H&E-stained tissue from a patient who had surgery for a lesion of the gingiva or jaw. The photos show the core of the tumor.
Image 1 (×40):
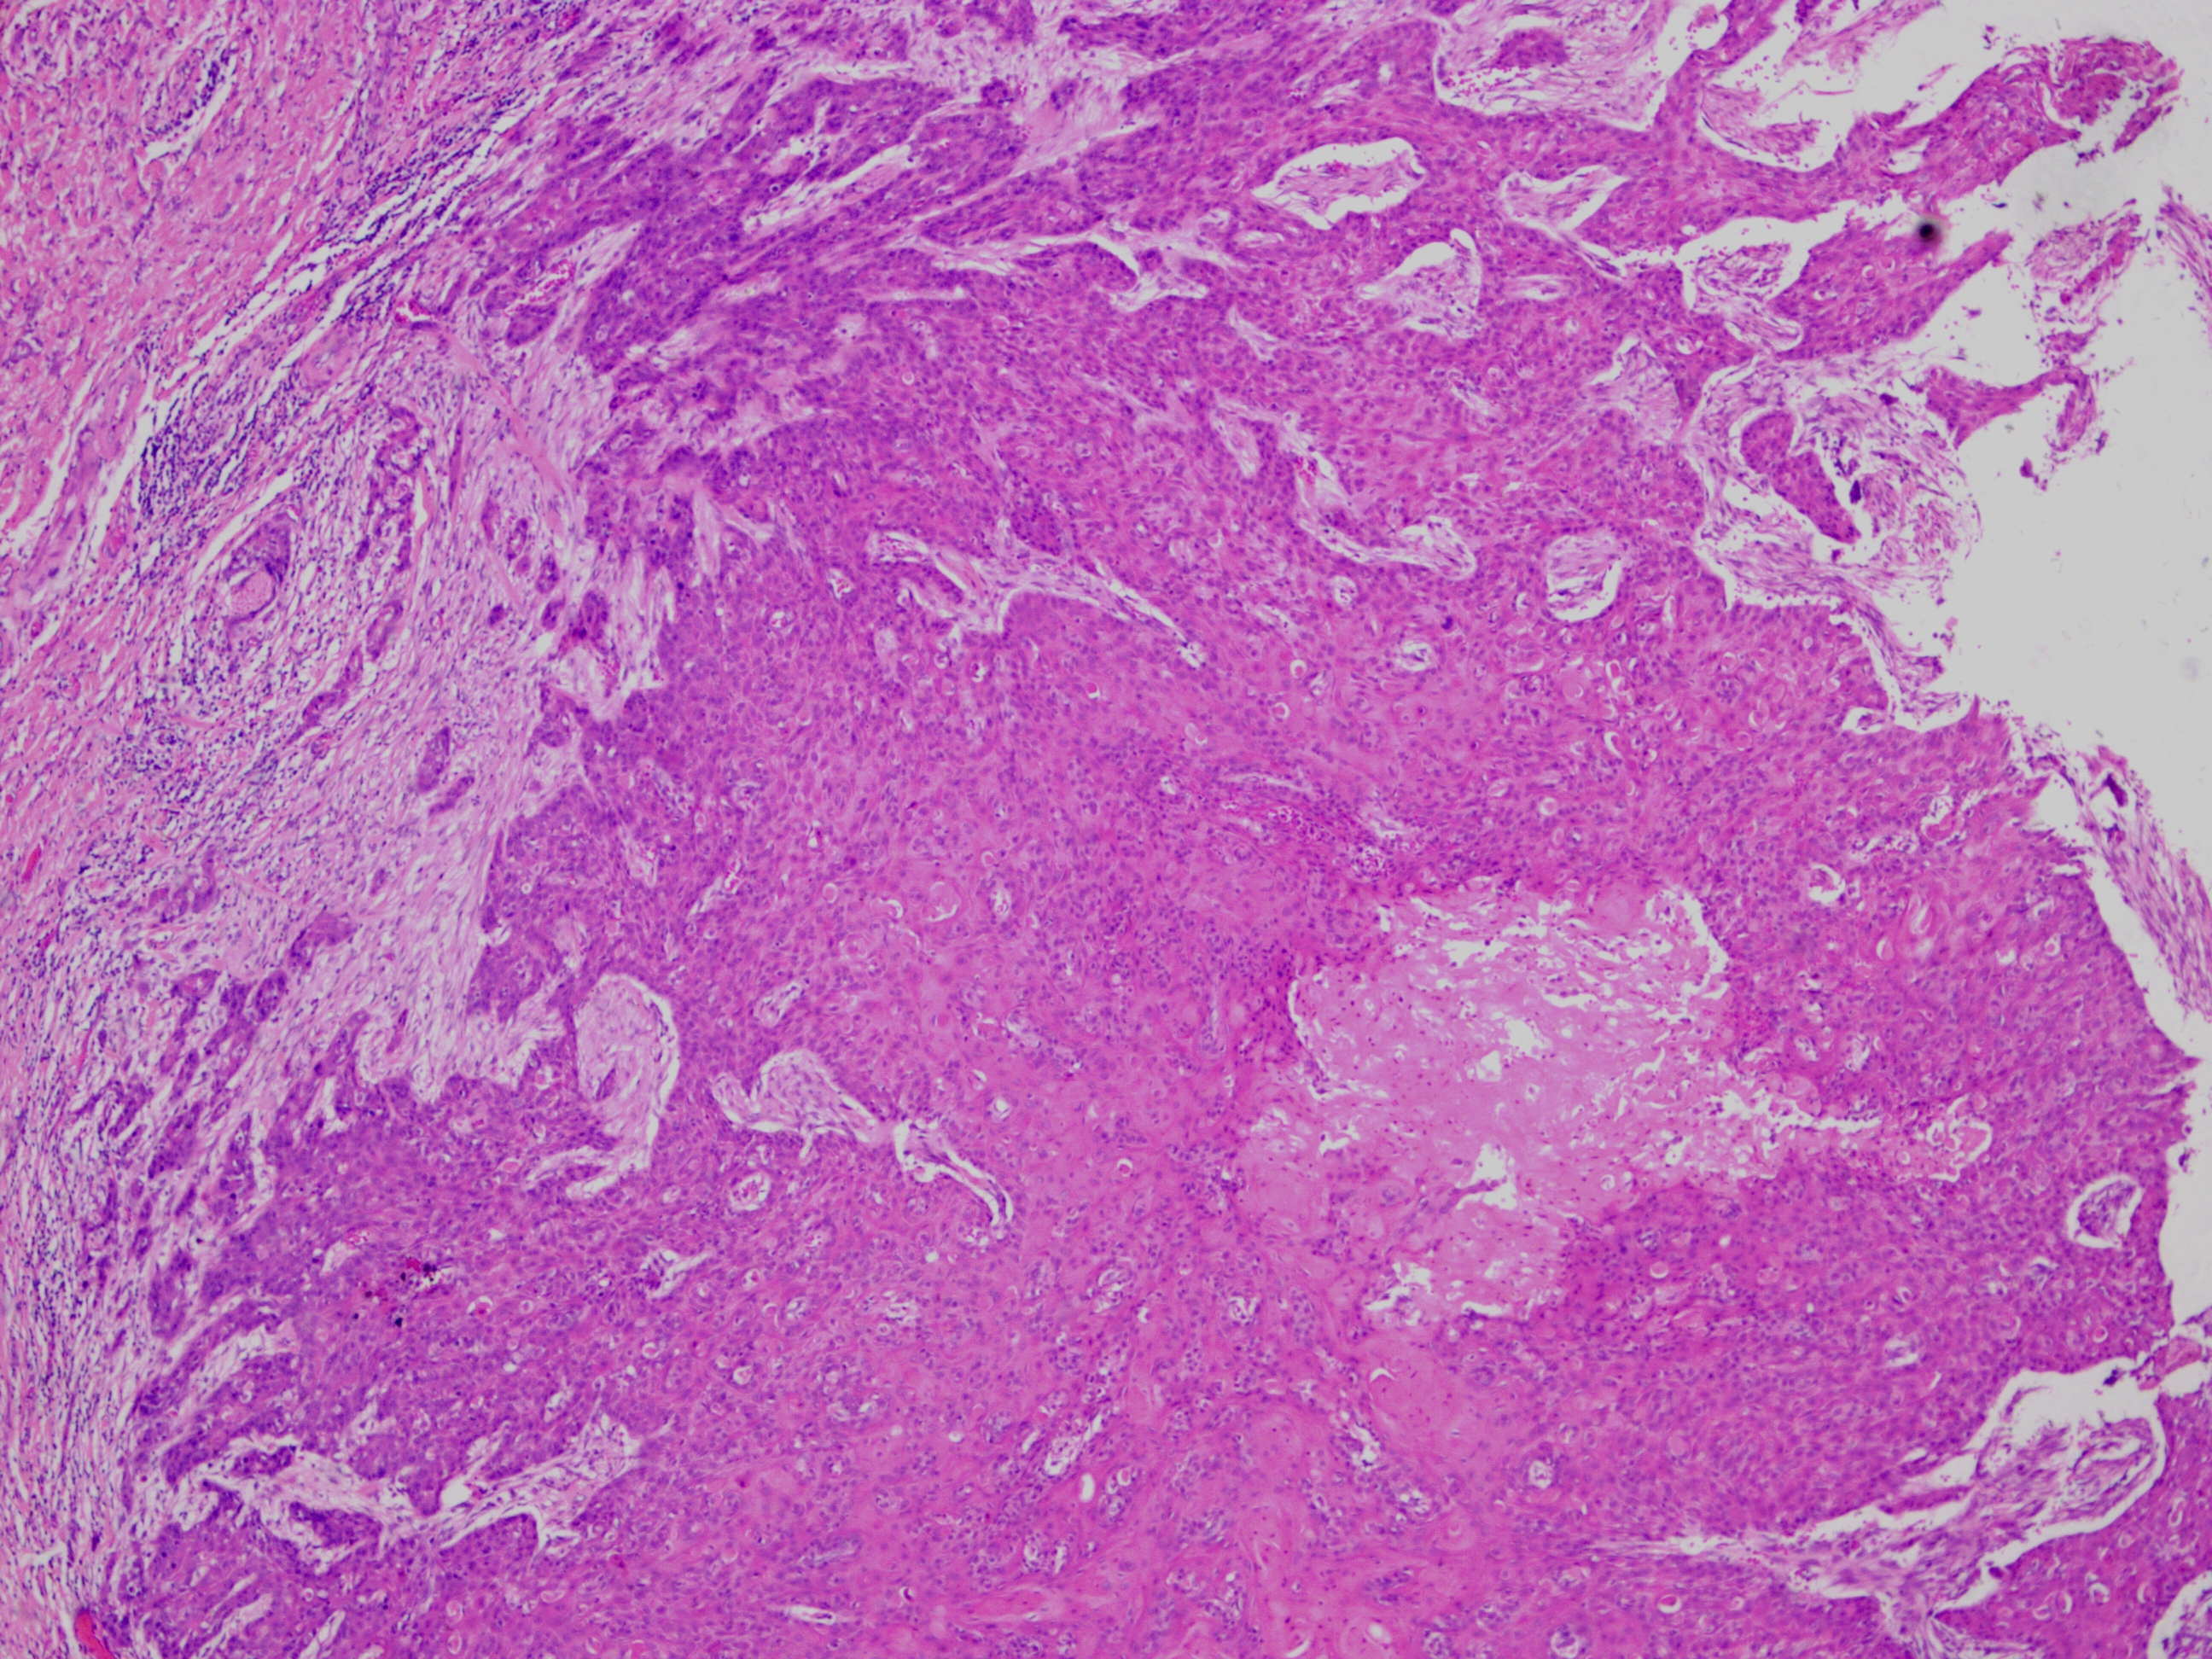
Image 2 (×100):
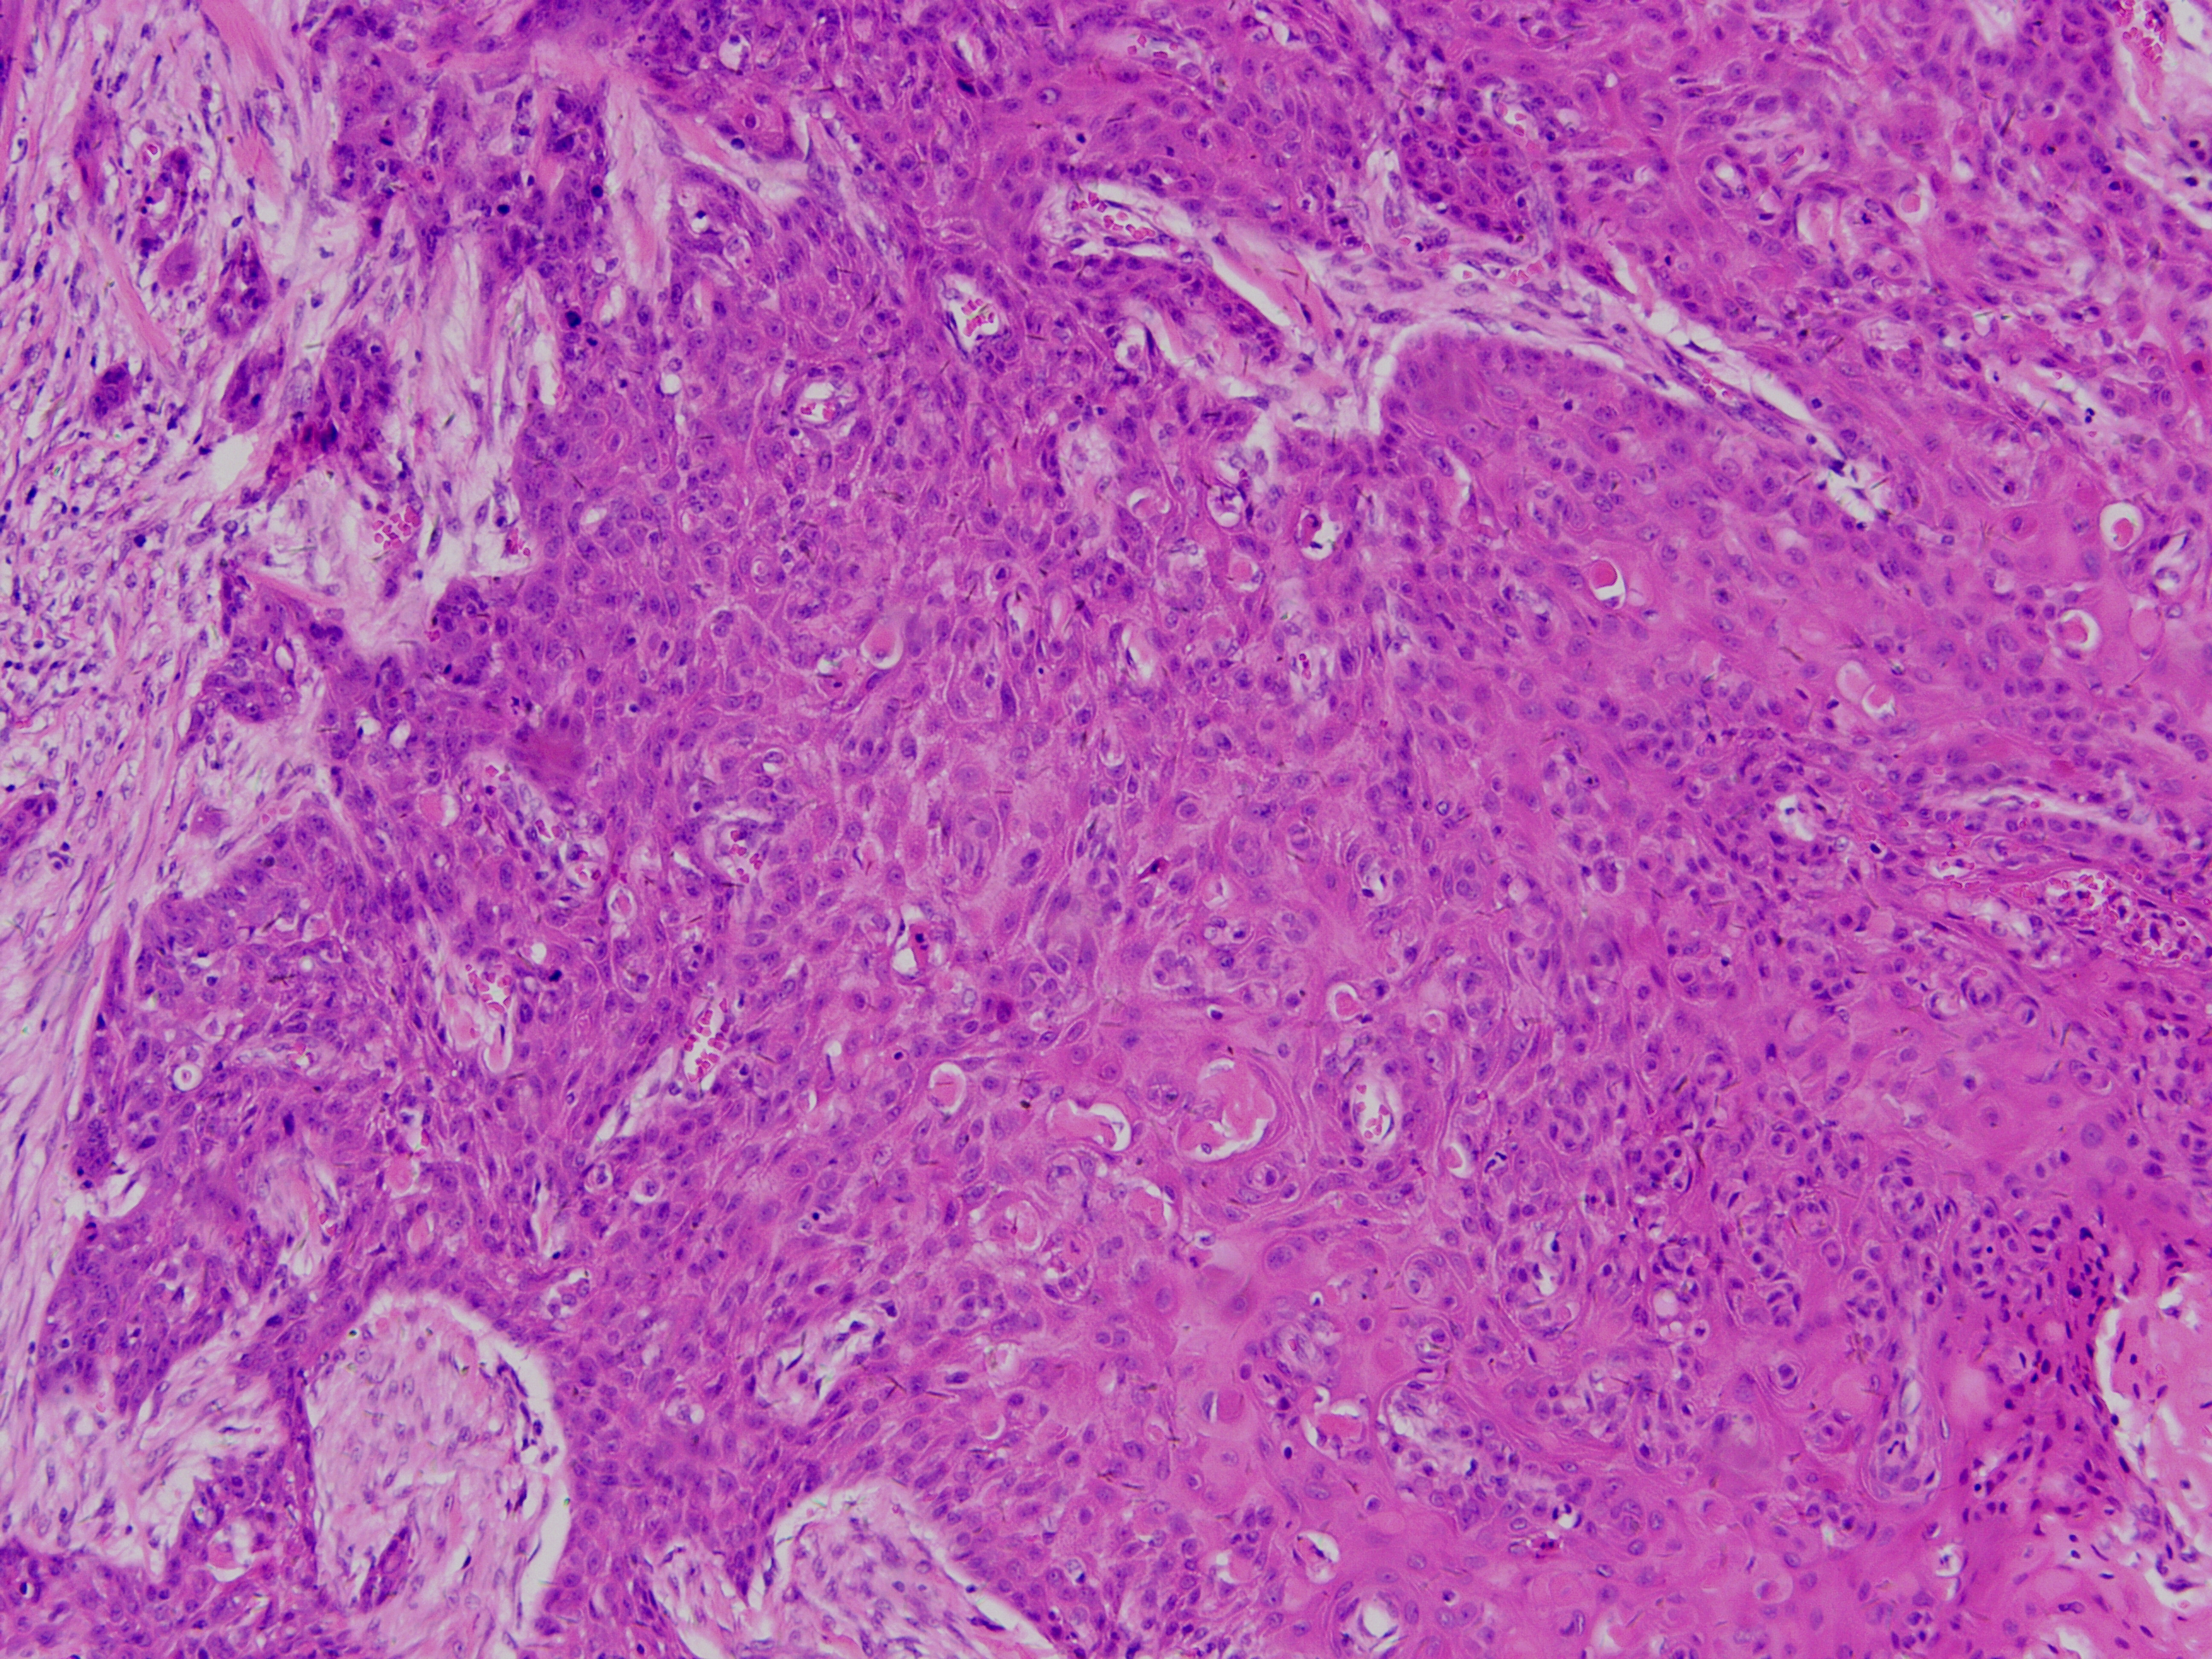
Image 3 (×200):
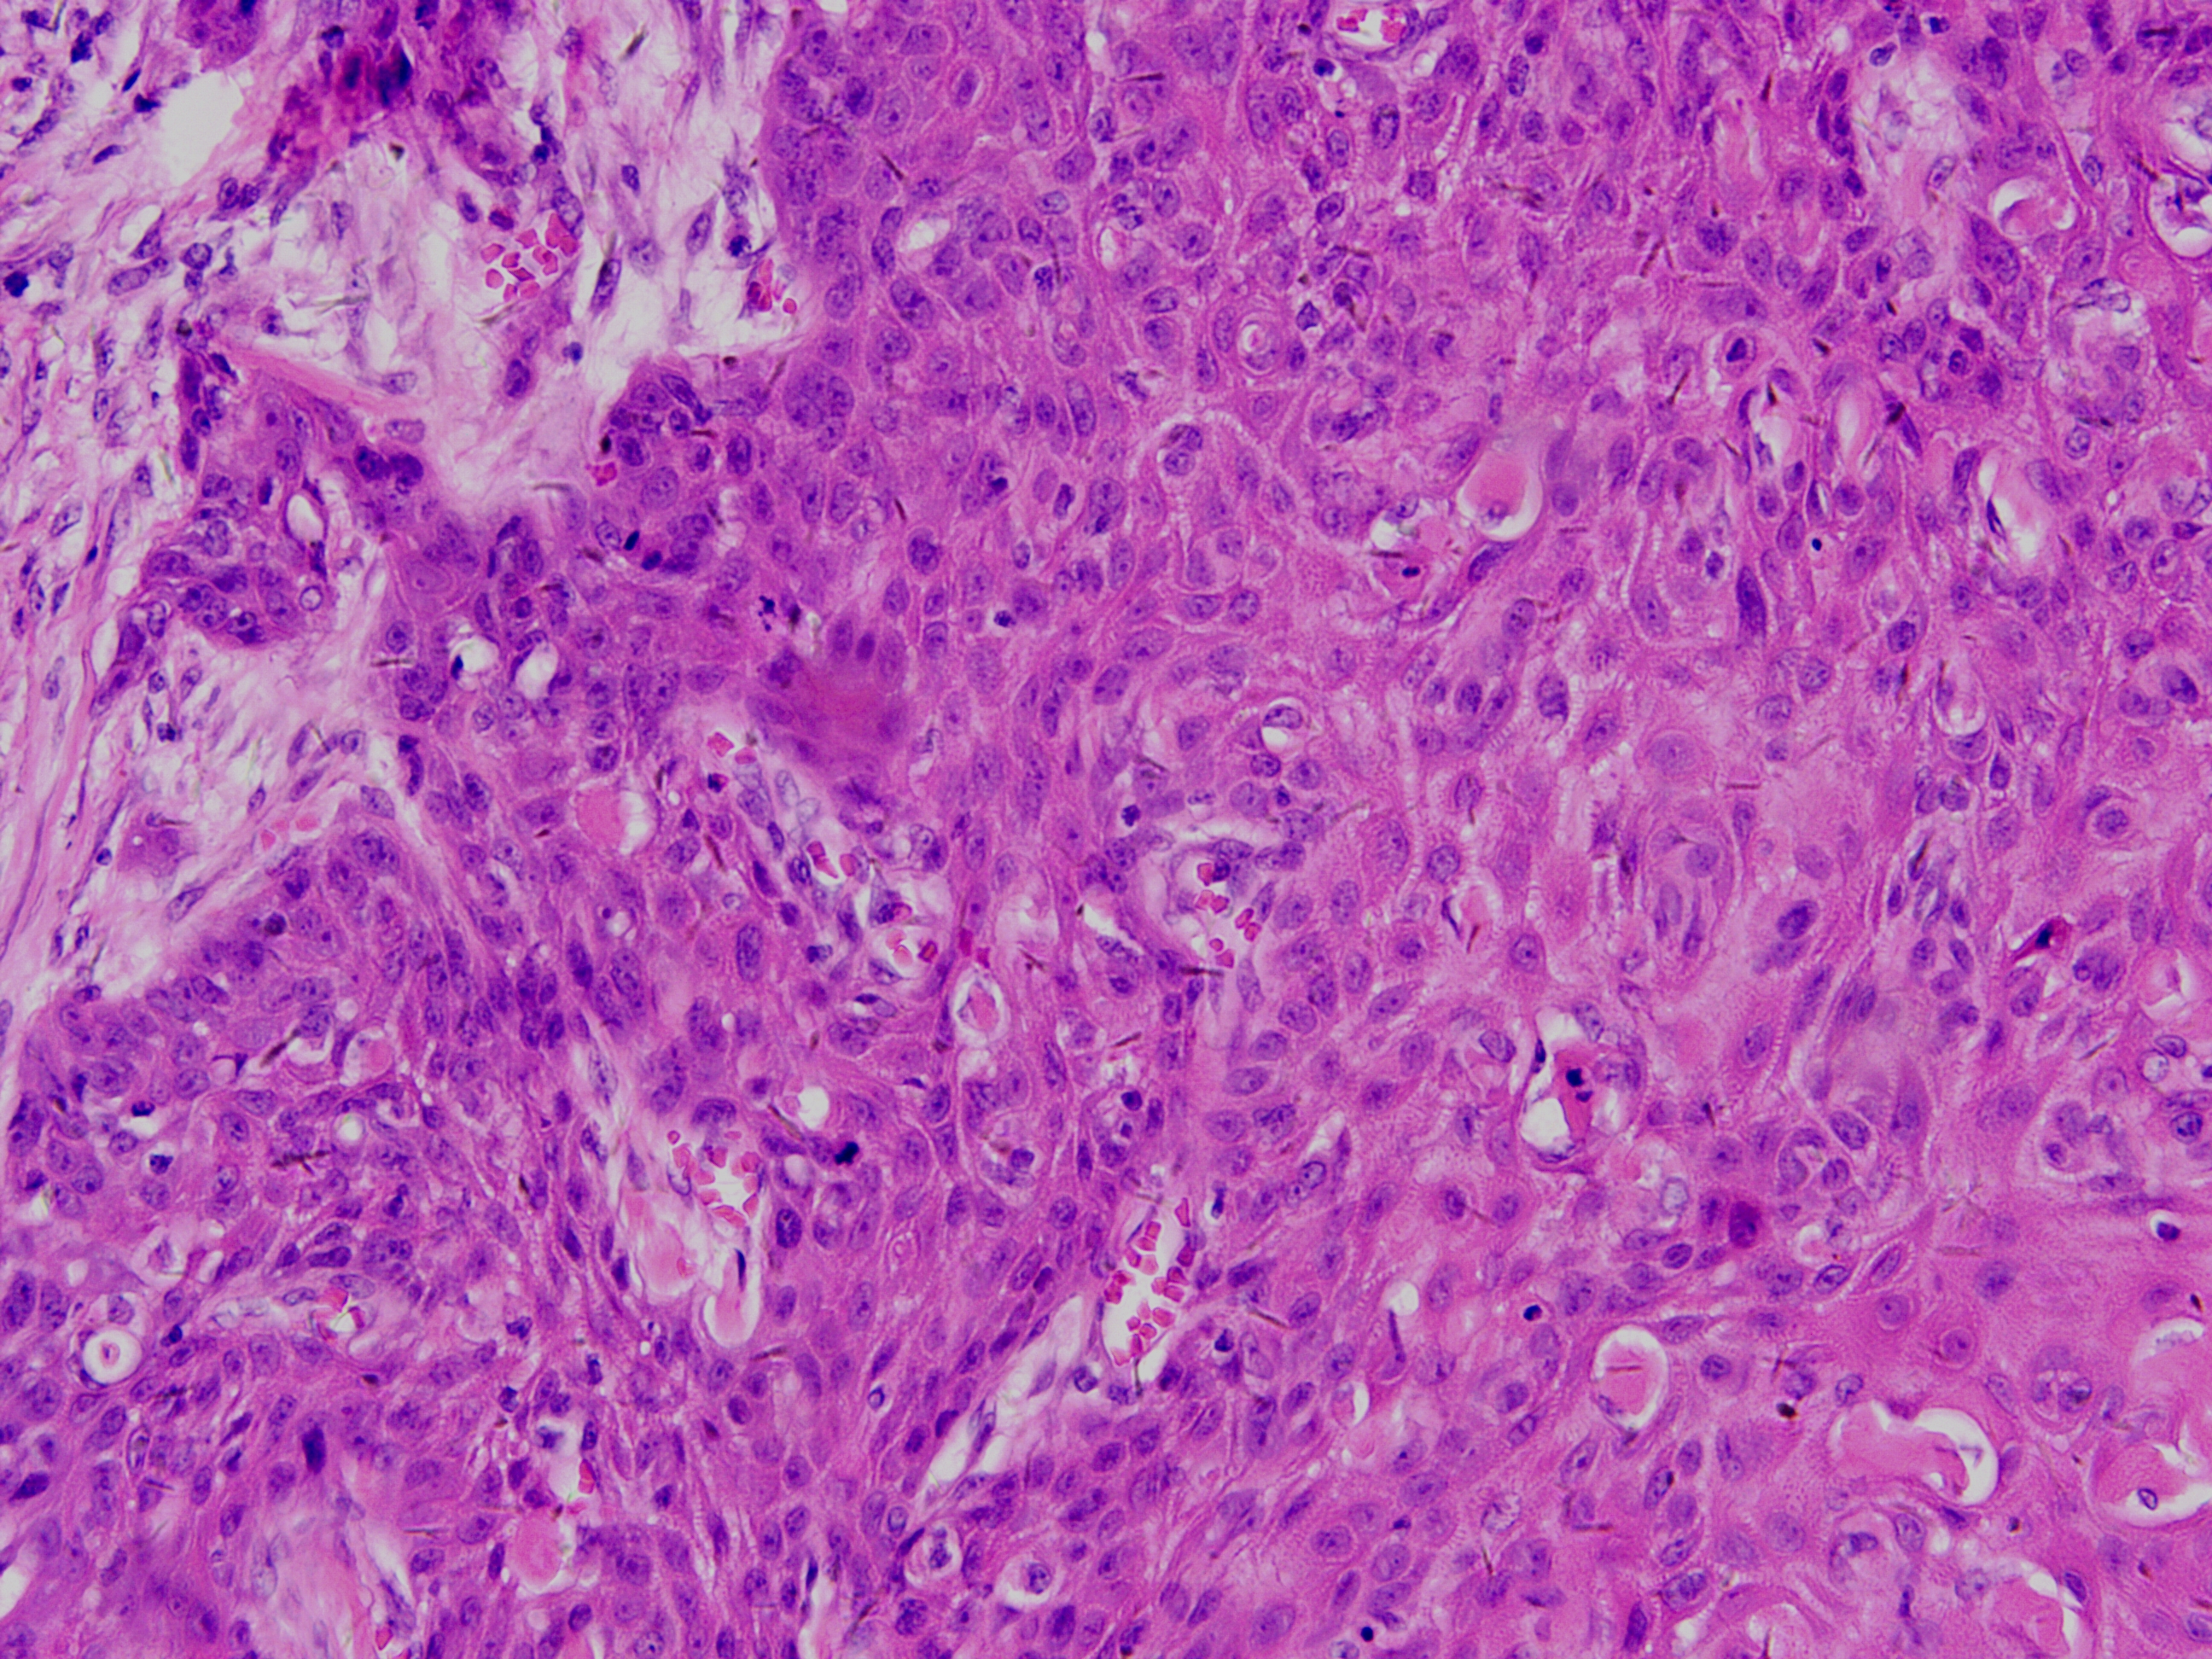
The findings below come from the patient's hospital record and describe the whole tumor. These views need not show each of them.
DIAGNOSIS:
Well differentiated oral squamous cell carcinoma.
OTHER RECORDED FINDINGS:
The patient's record lists perineural invasion. The record does not list vascular invasion or metastasis to head and neck lymph nodes. The resection margin was recorded as negative.